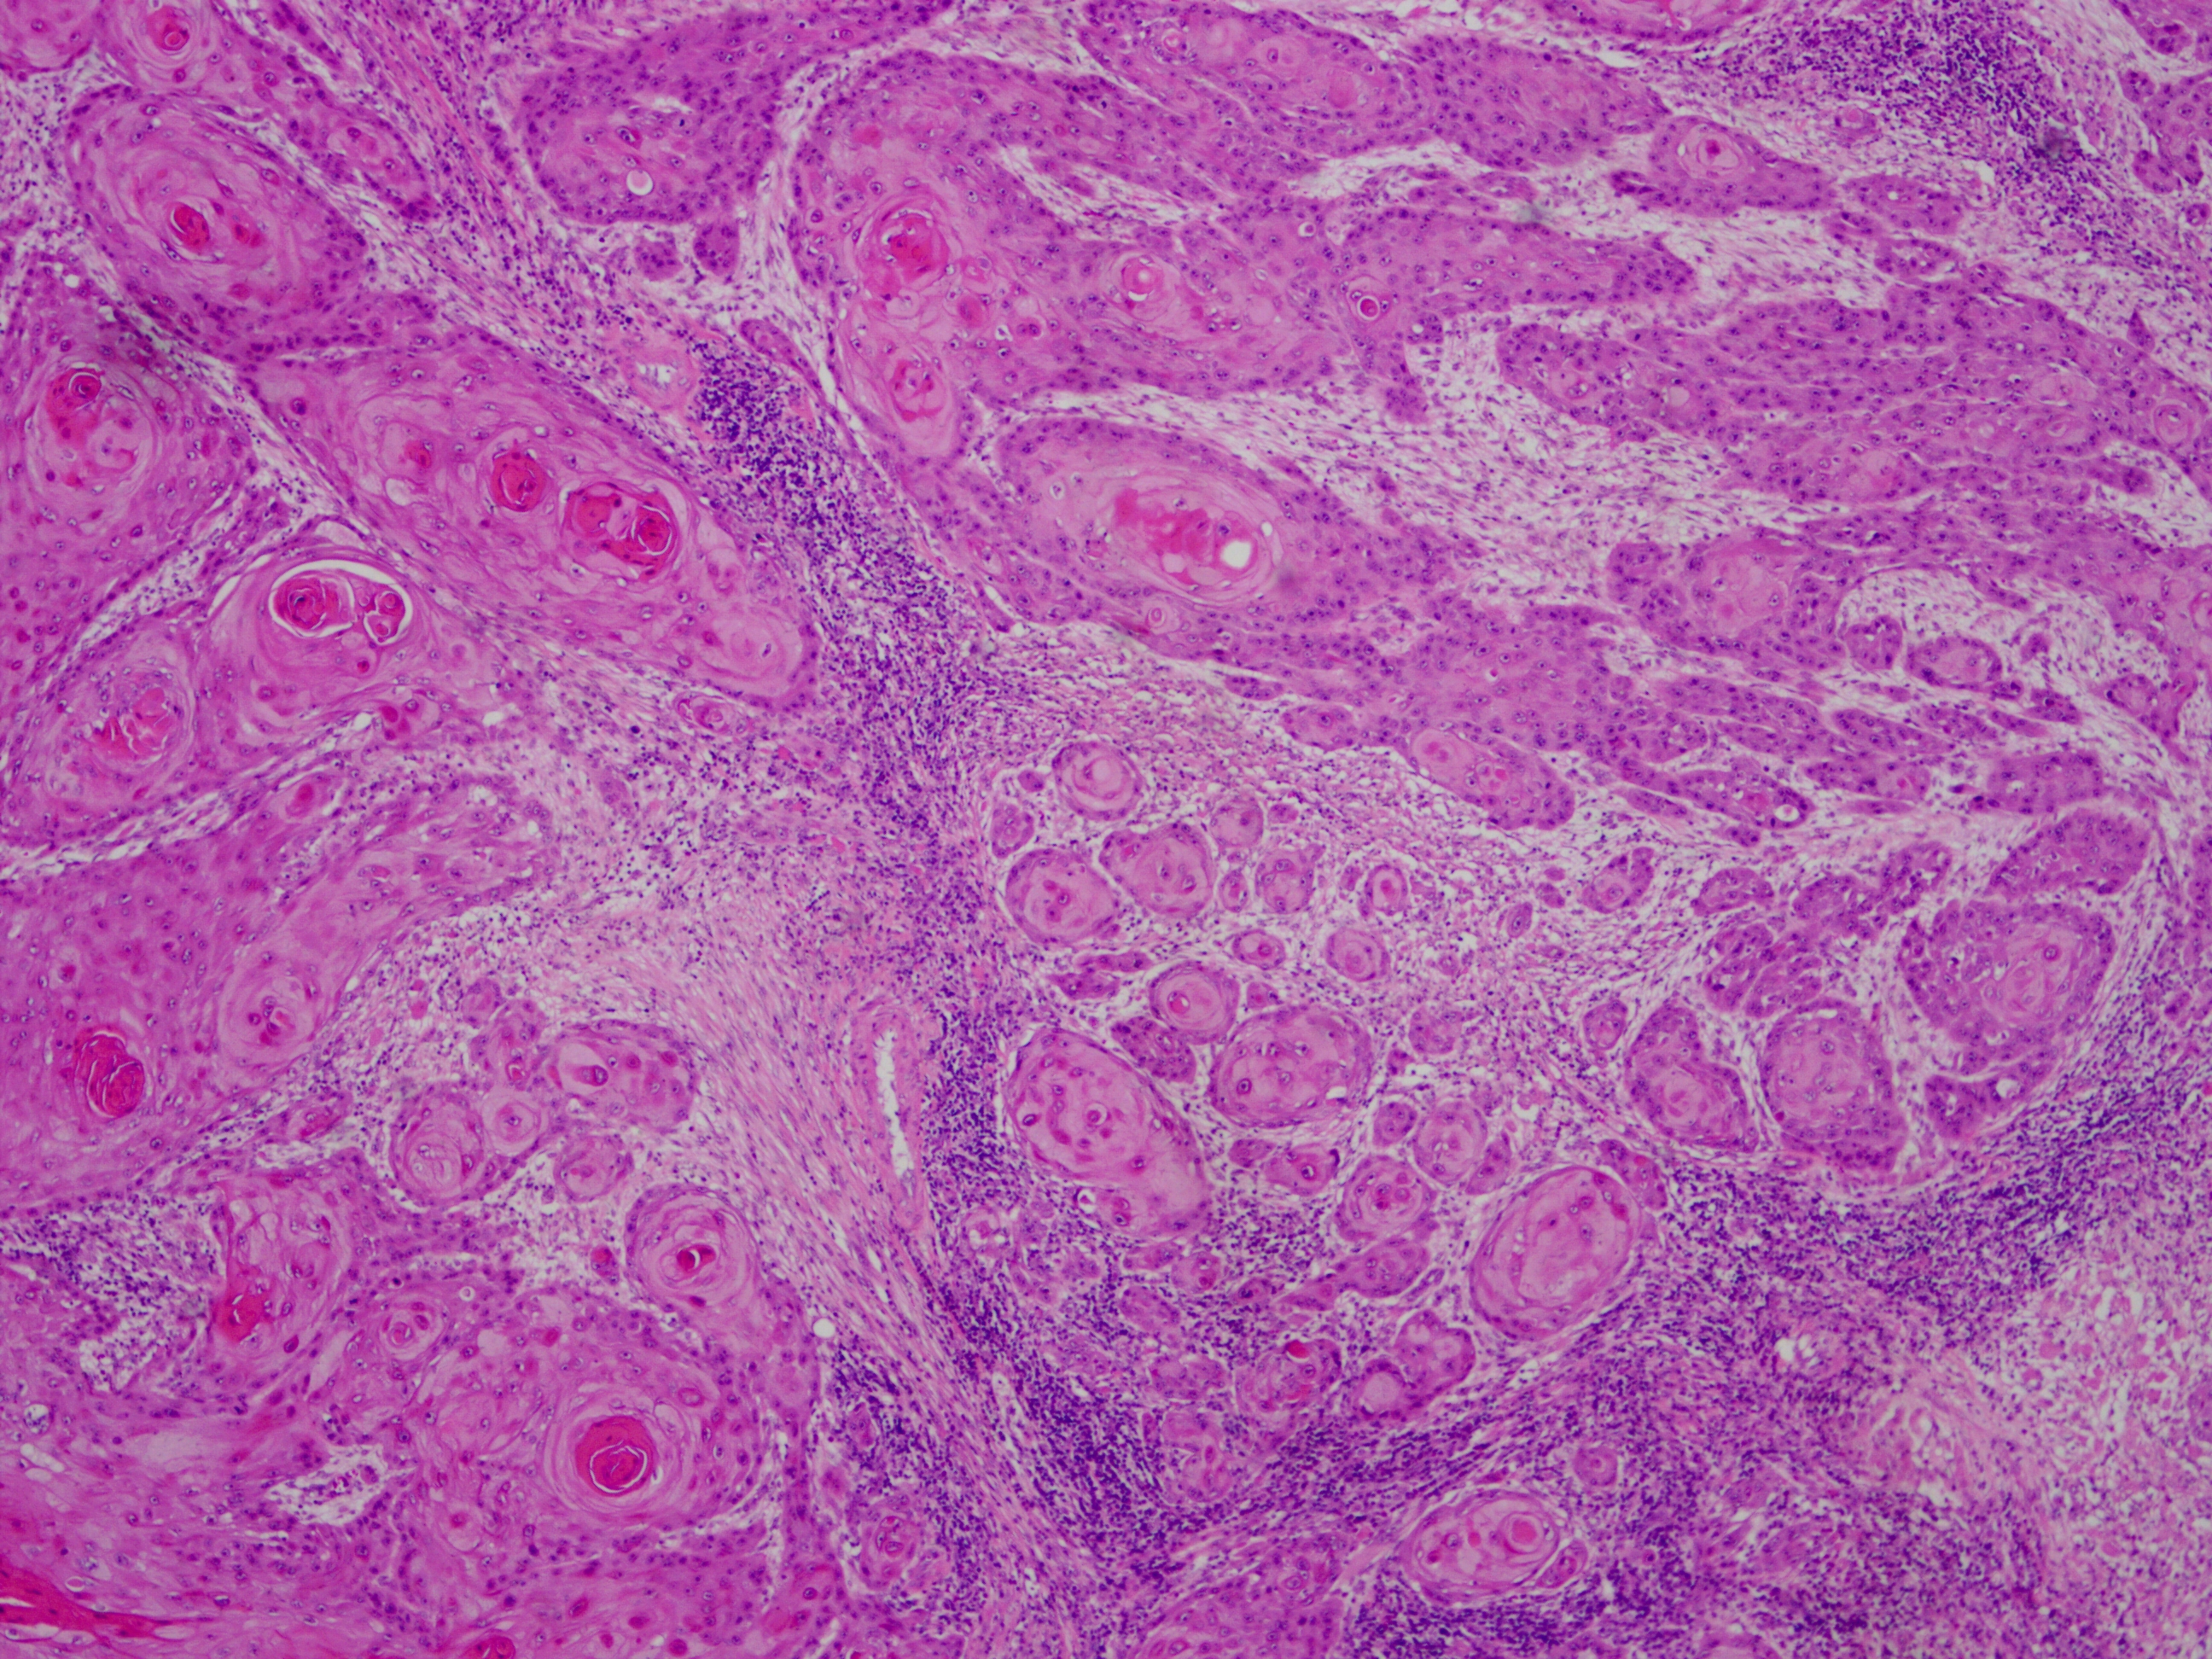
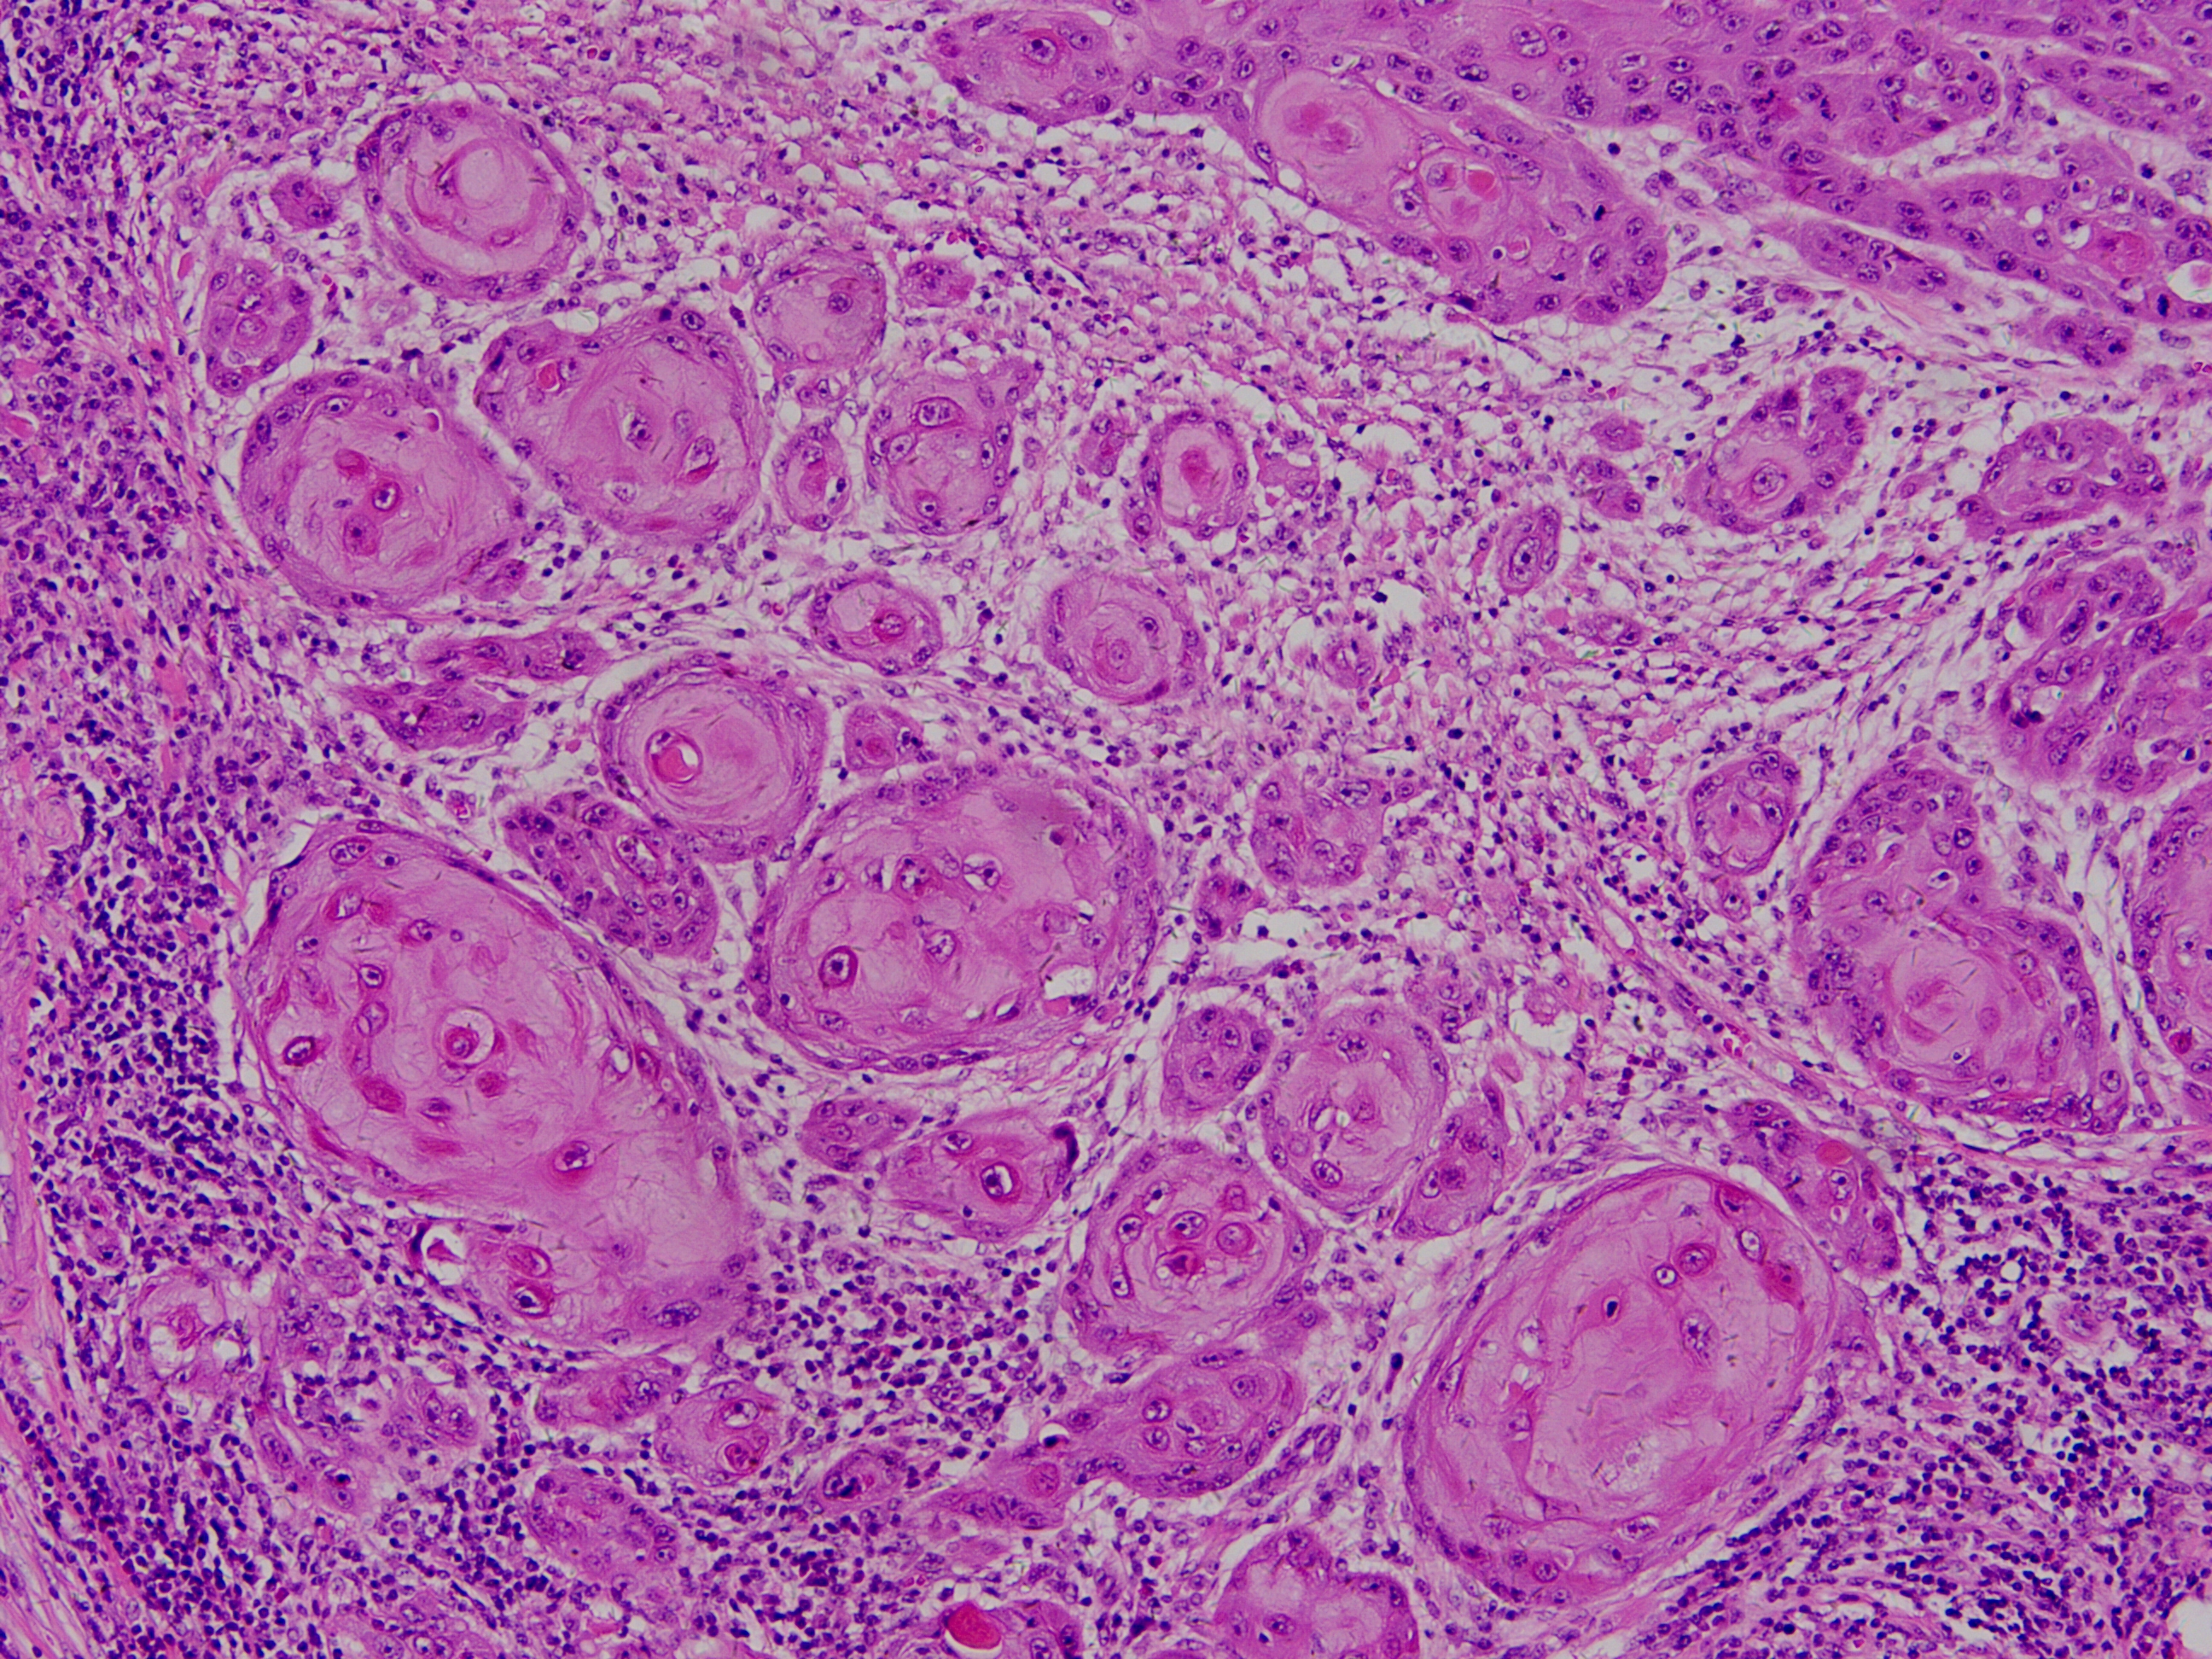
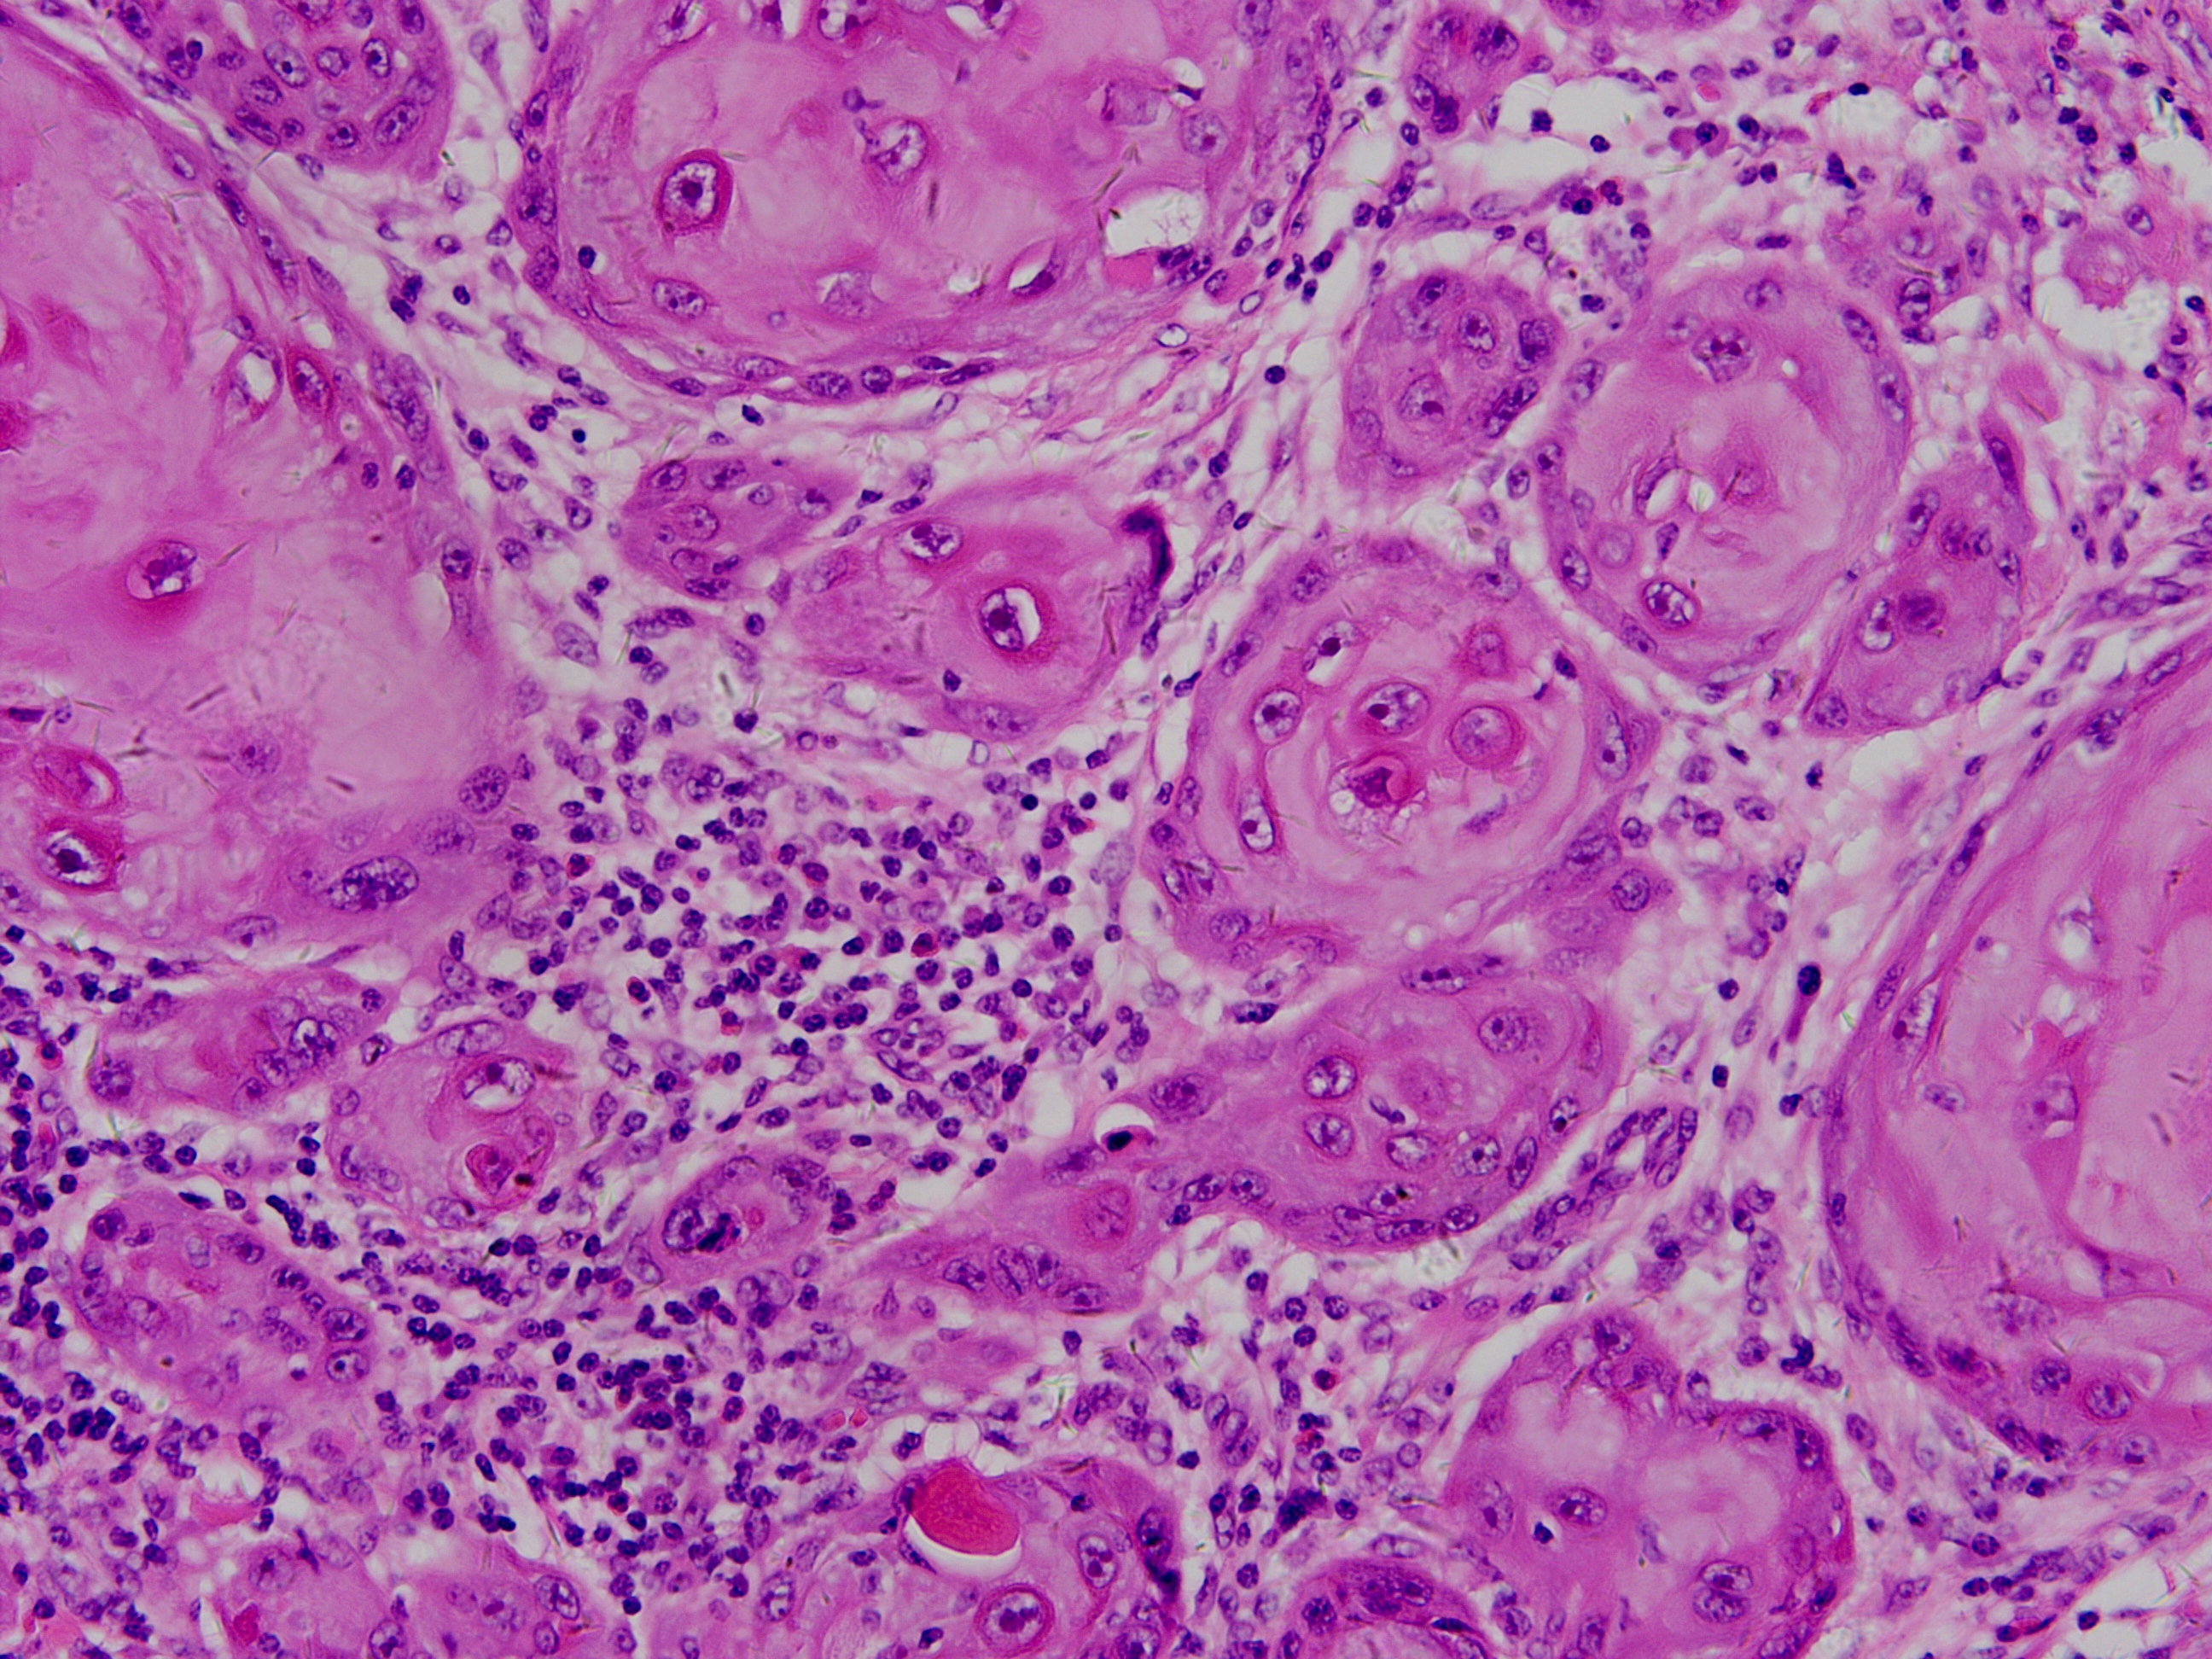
Three microscope photos at total magnifications of 40×, 100× and 200×, in that order: a lesion removed from the tongue, stained with H&E, showing the center of the lesion.
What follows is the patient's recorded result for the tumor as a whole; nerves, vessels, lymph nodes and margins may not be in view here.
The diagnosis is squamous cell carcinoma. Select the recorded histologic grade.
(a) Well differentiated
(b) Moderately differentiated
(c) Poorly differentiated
Moderately differentiated (option b).
The record notes perineural invasion and metastasis to head and neck lymph nodes. There is no record of vascular invasion. The resection margin was negative.